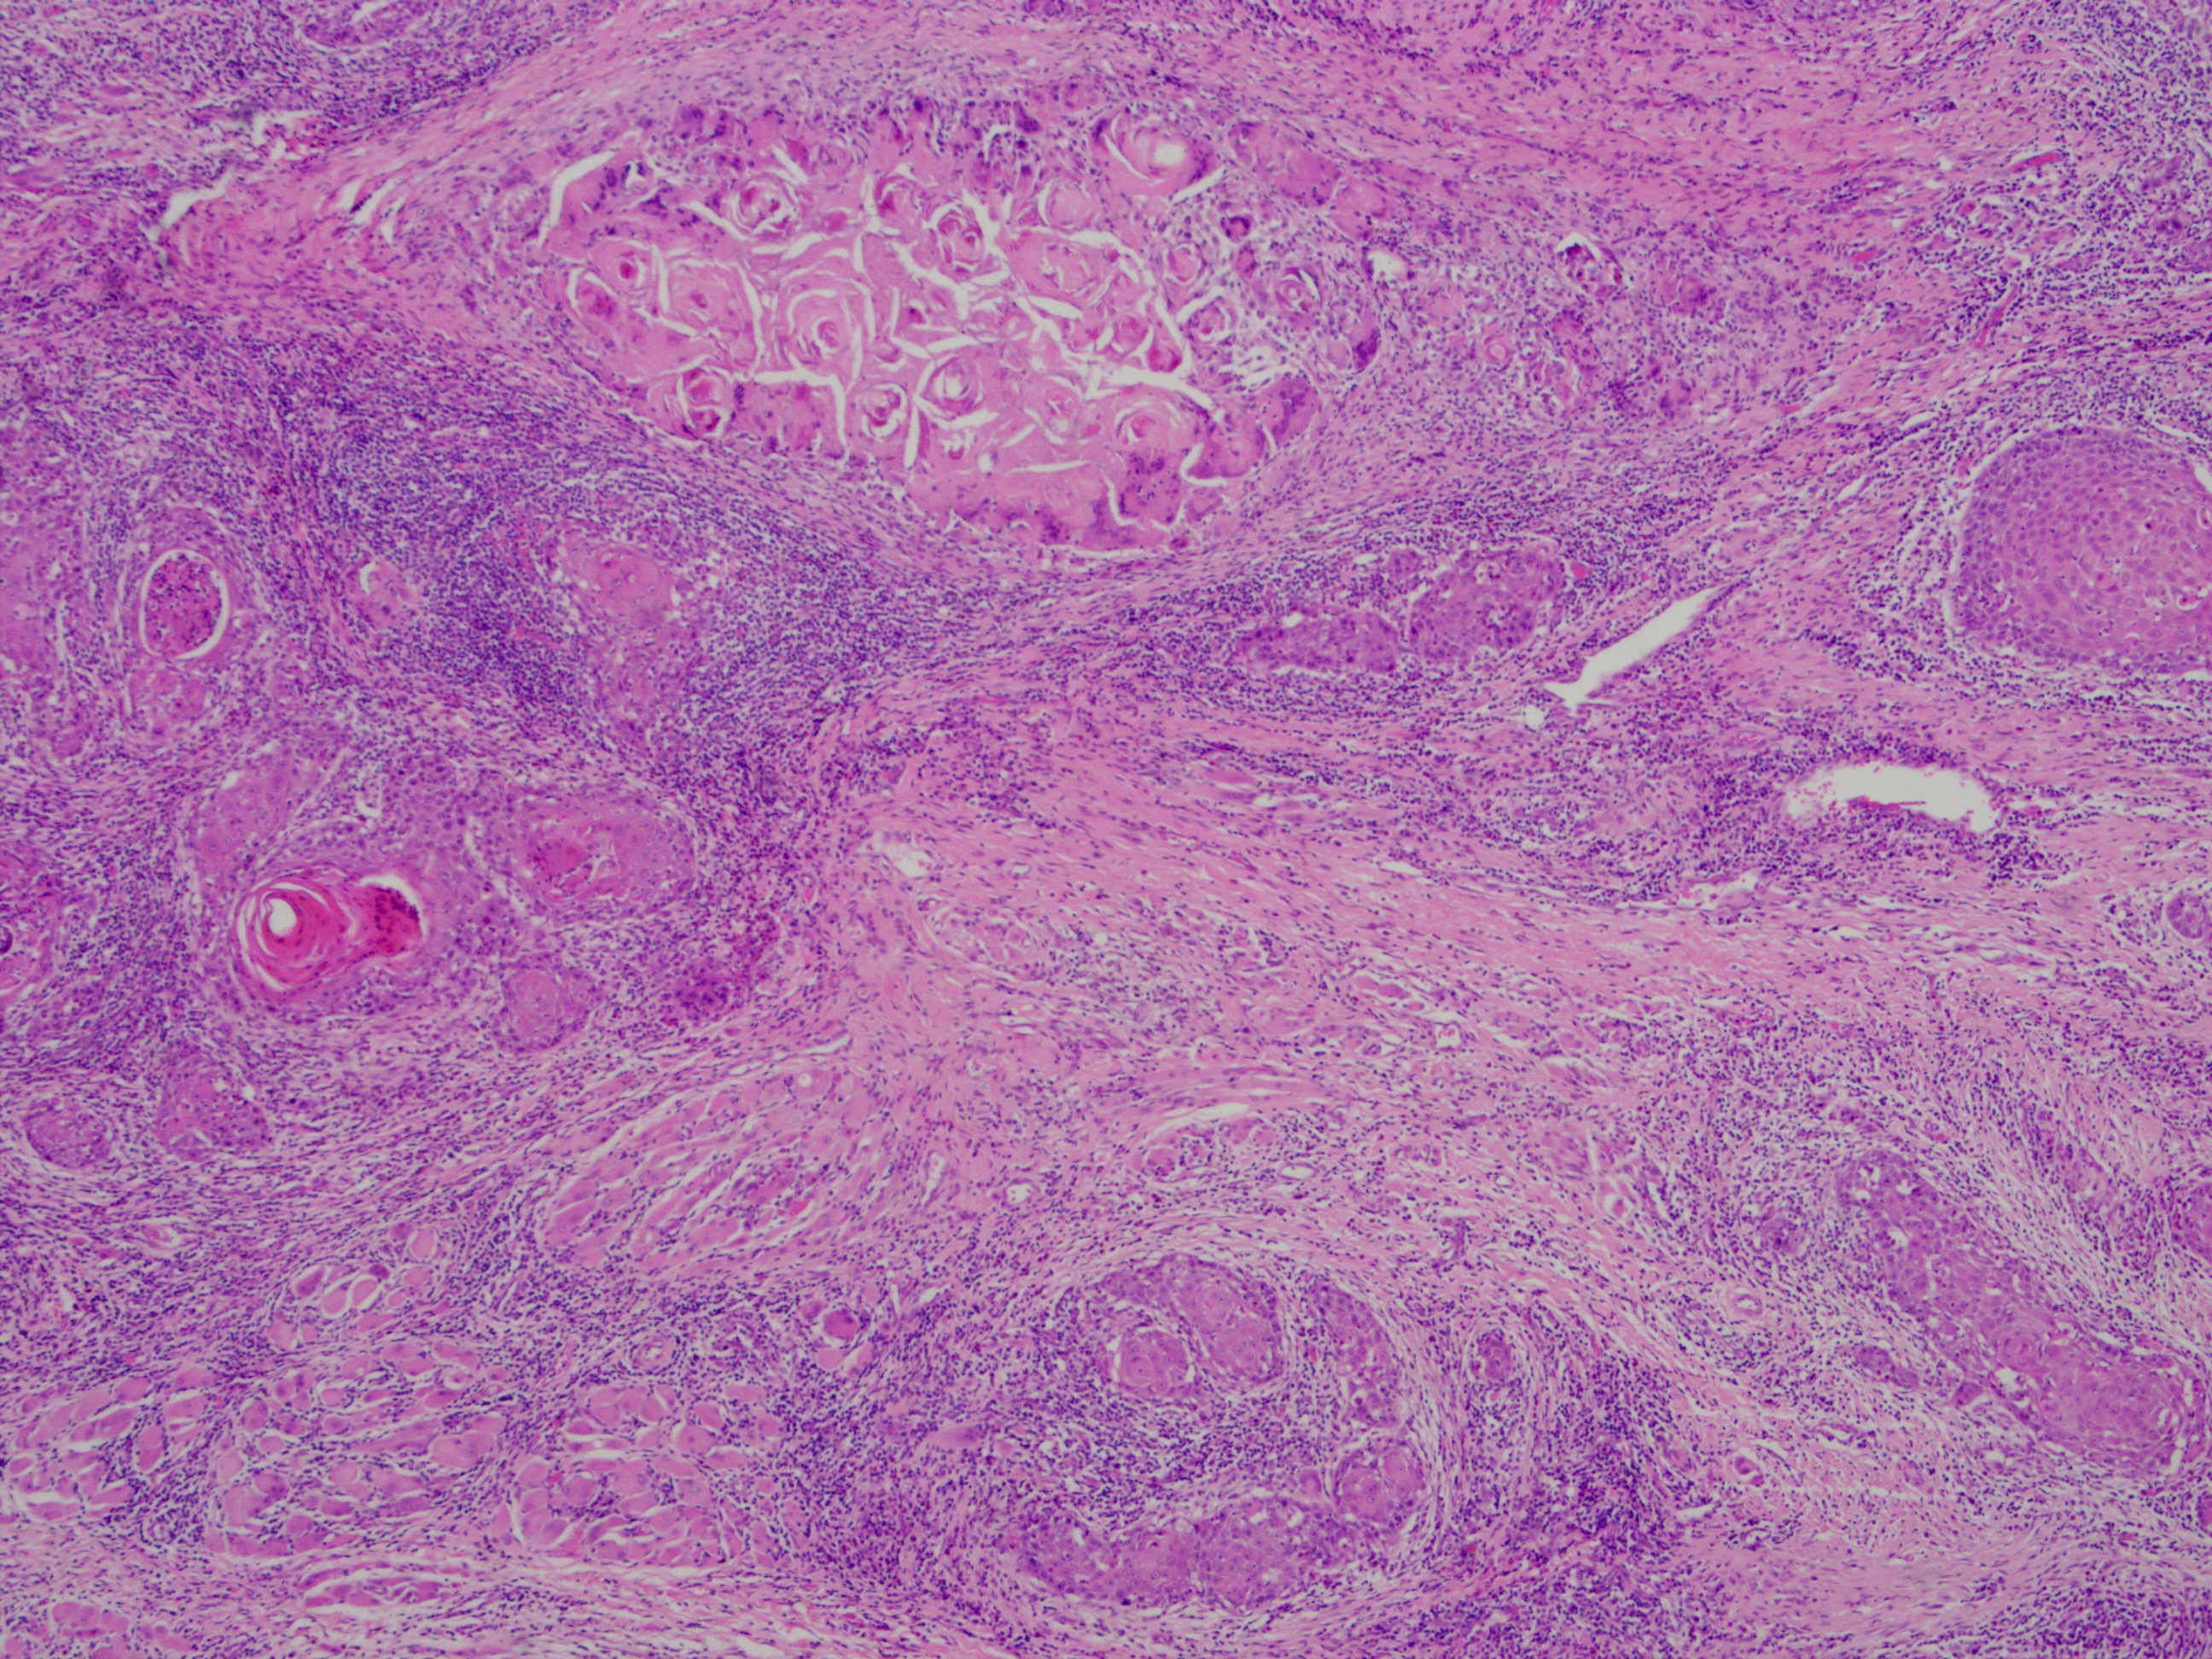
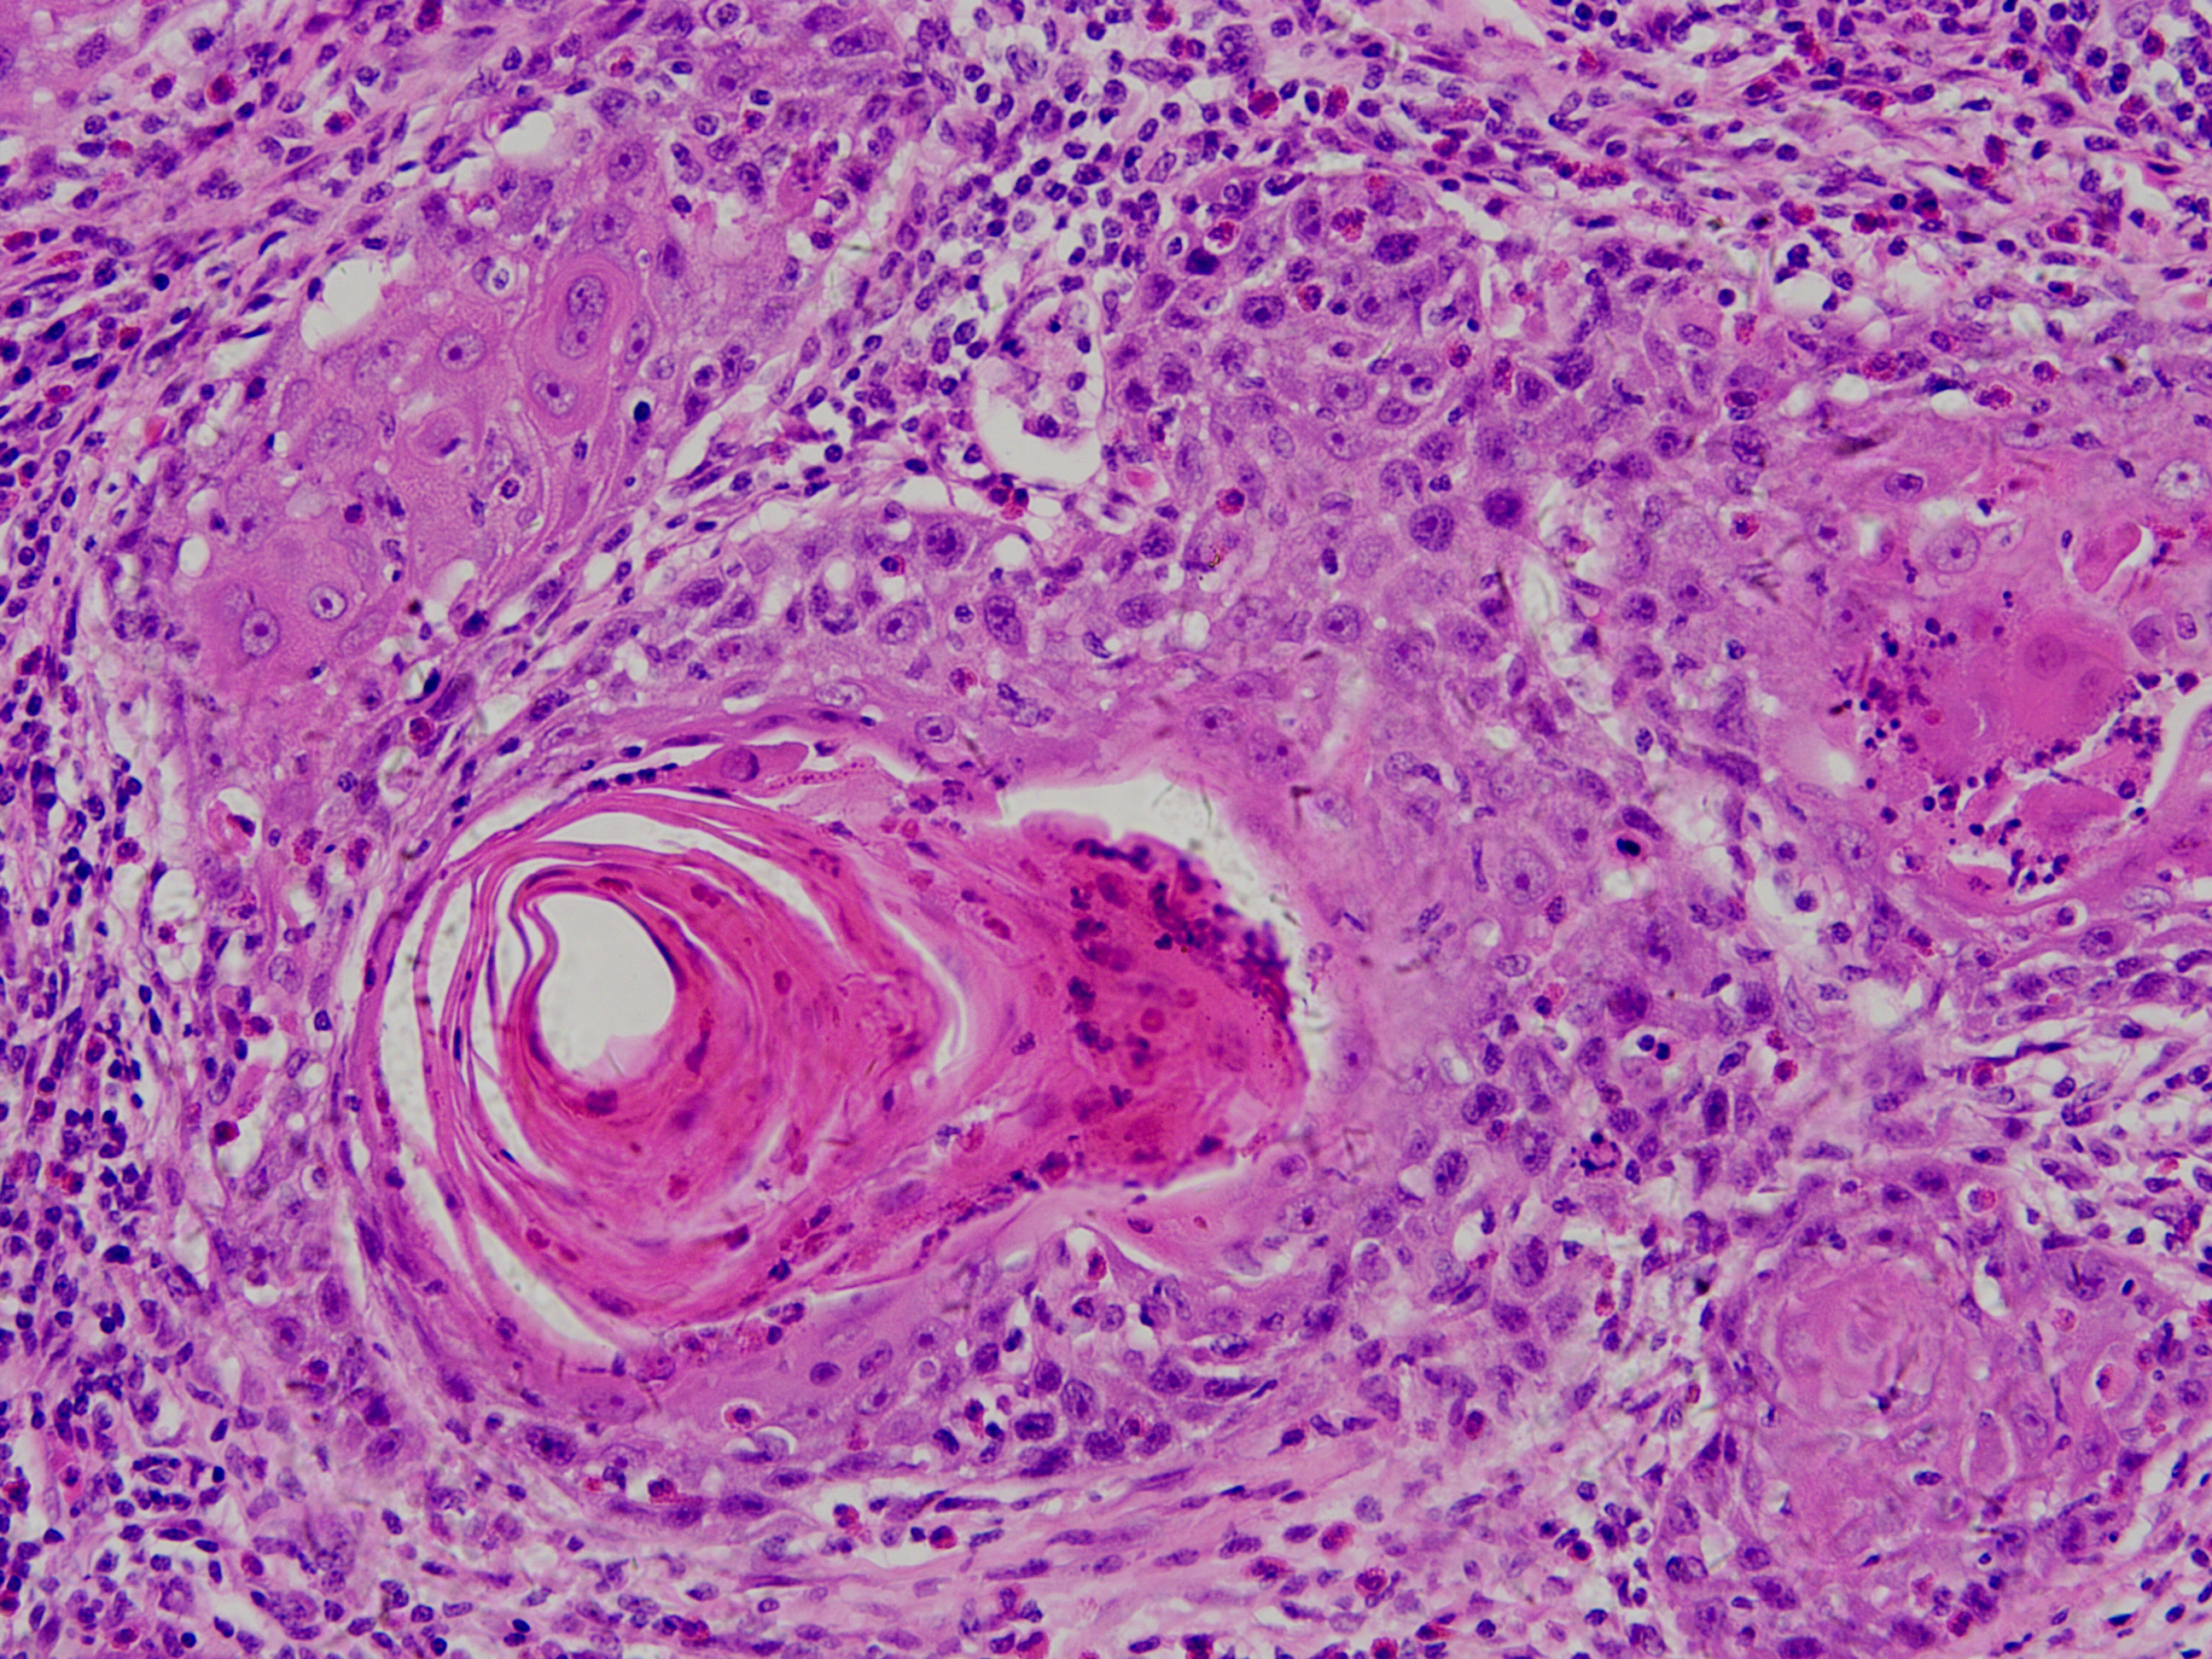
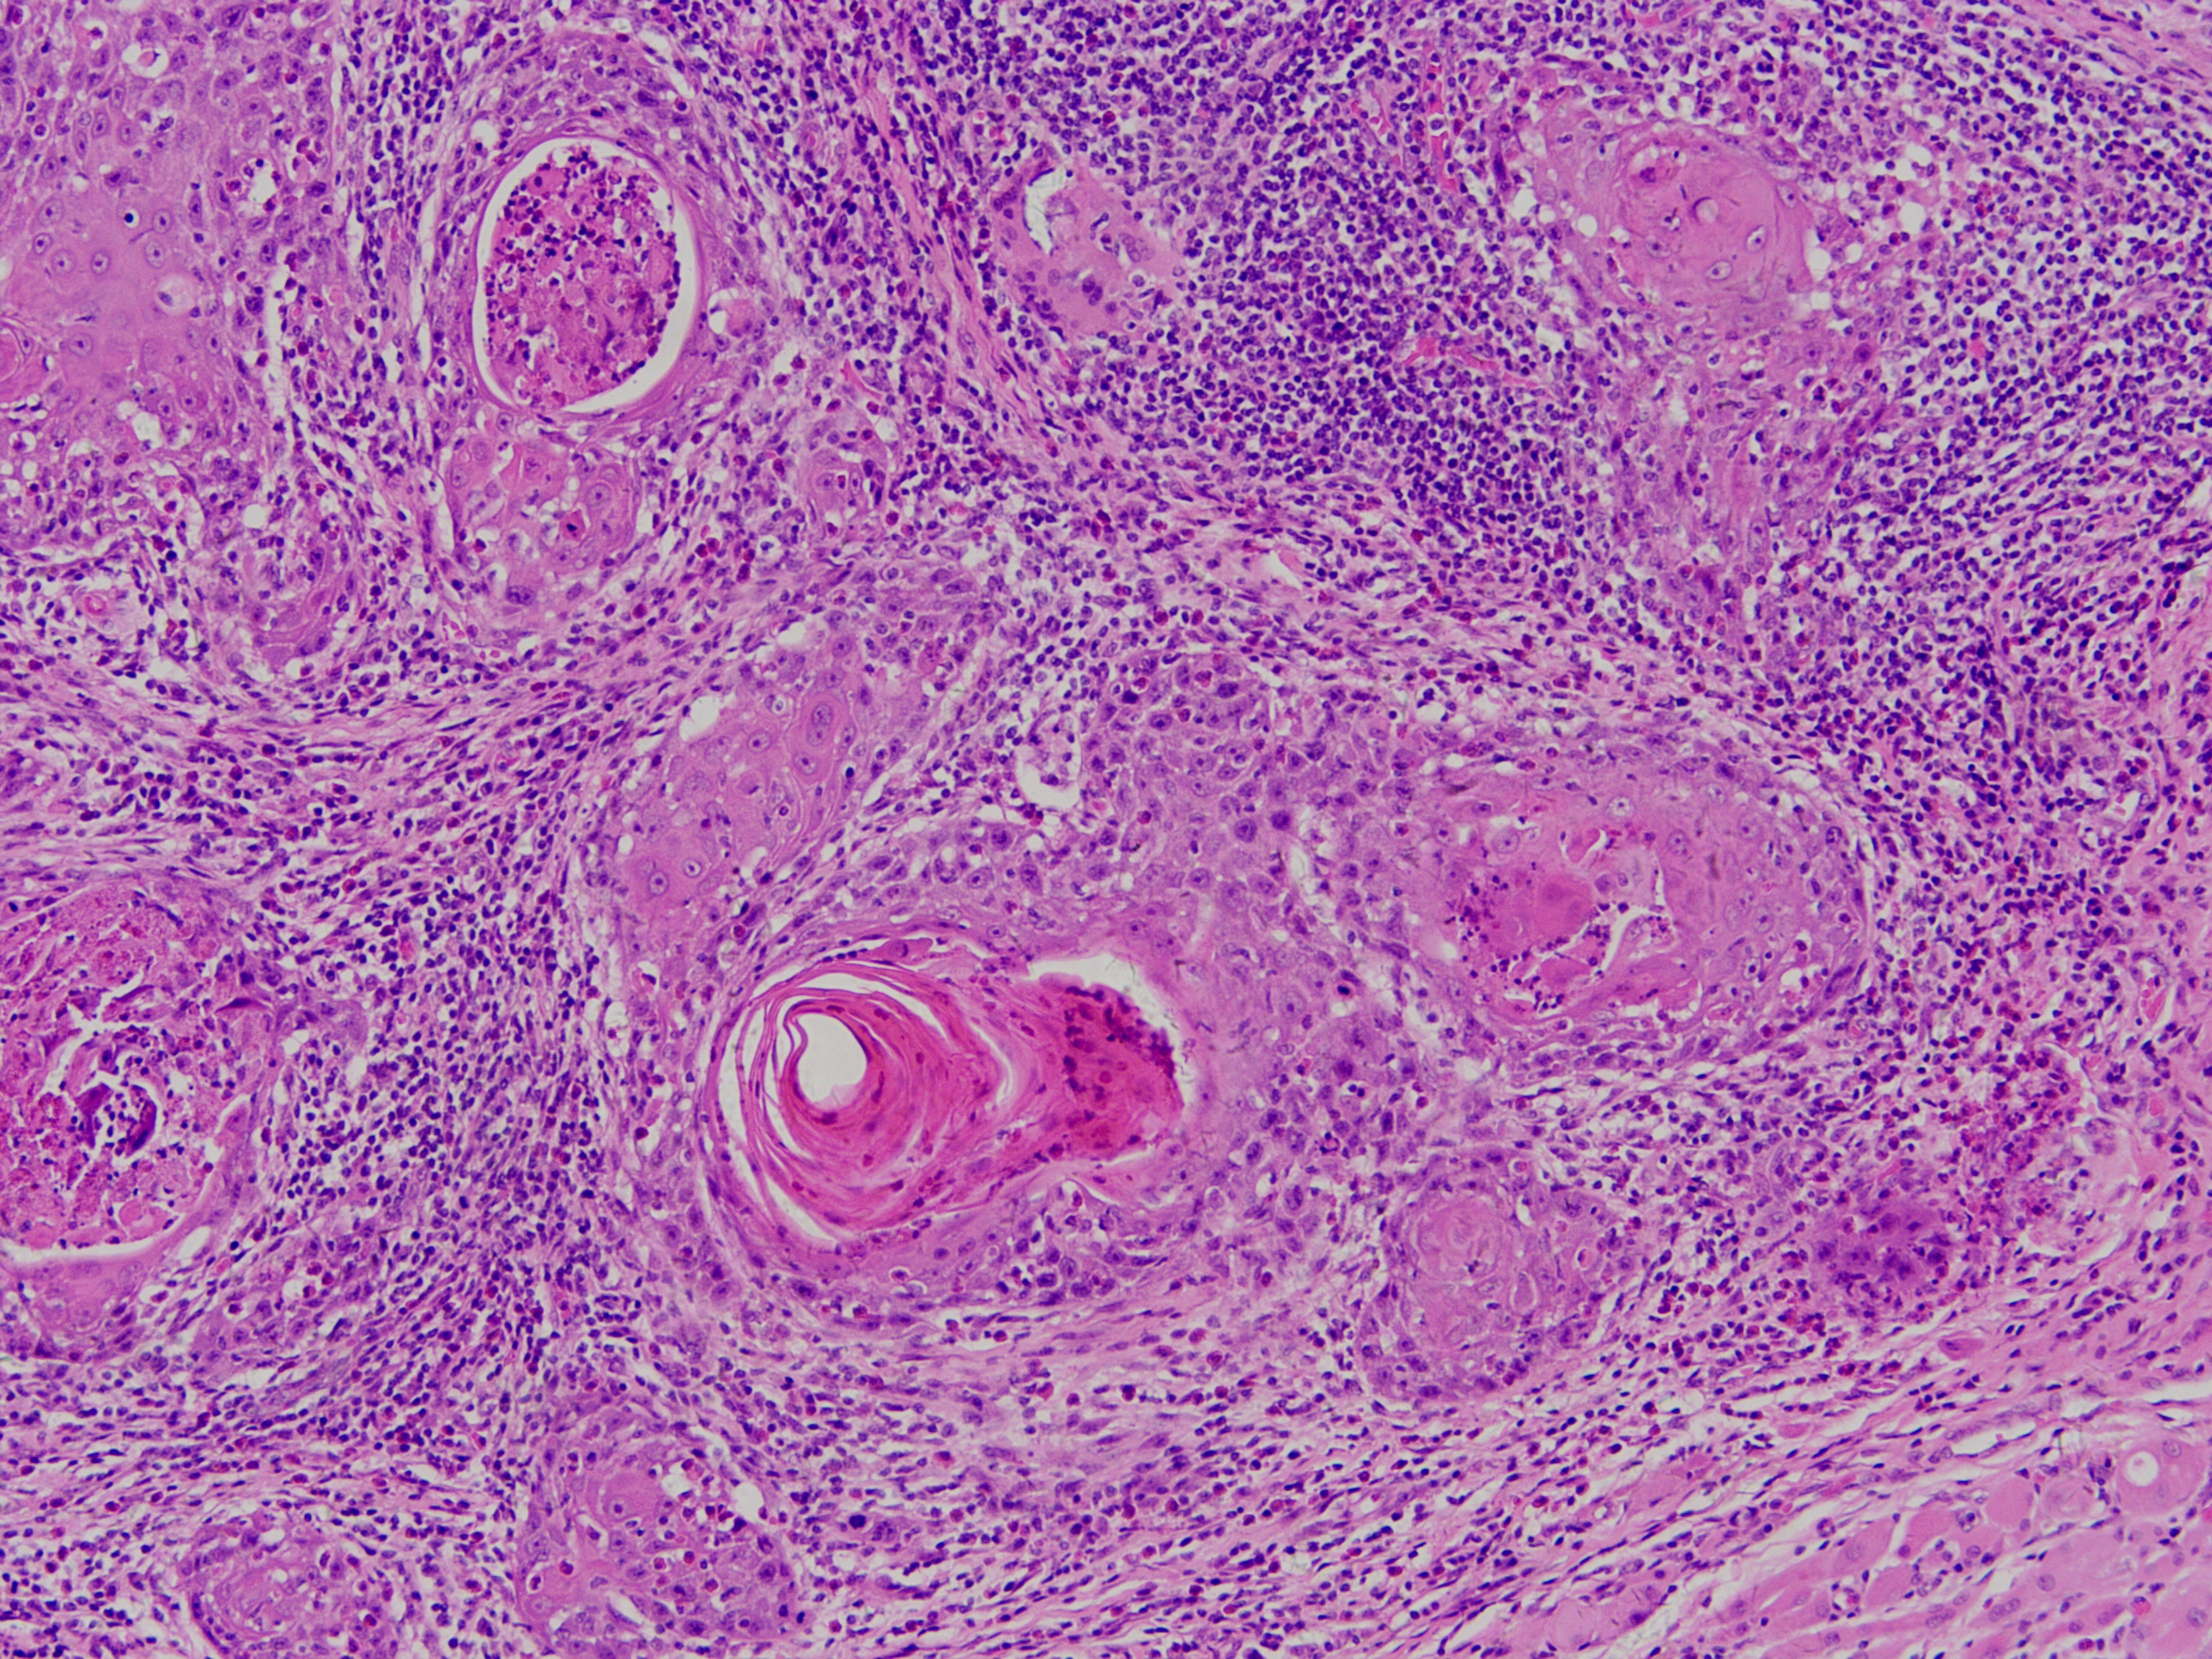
H&E section from the oropharynx or palate showing the tumor core at ×40, ×200 and ×100, in that order.
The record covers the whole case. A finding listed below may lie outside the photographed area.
The recorded diagnosis is squamous cell carcinoma (SCC), moderately differentiated. The patient's record lists metastasis to head and neck lymph nodes. The record shows no vascular invasion or perineural invasion. The surgical margin was recorded as negative.